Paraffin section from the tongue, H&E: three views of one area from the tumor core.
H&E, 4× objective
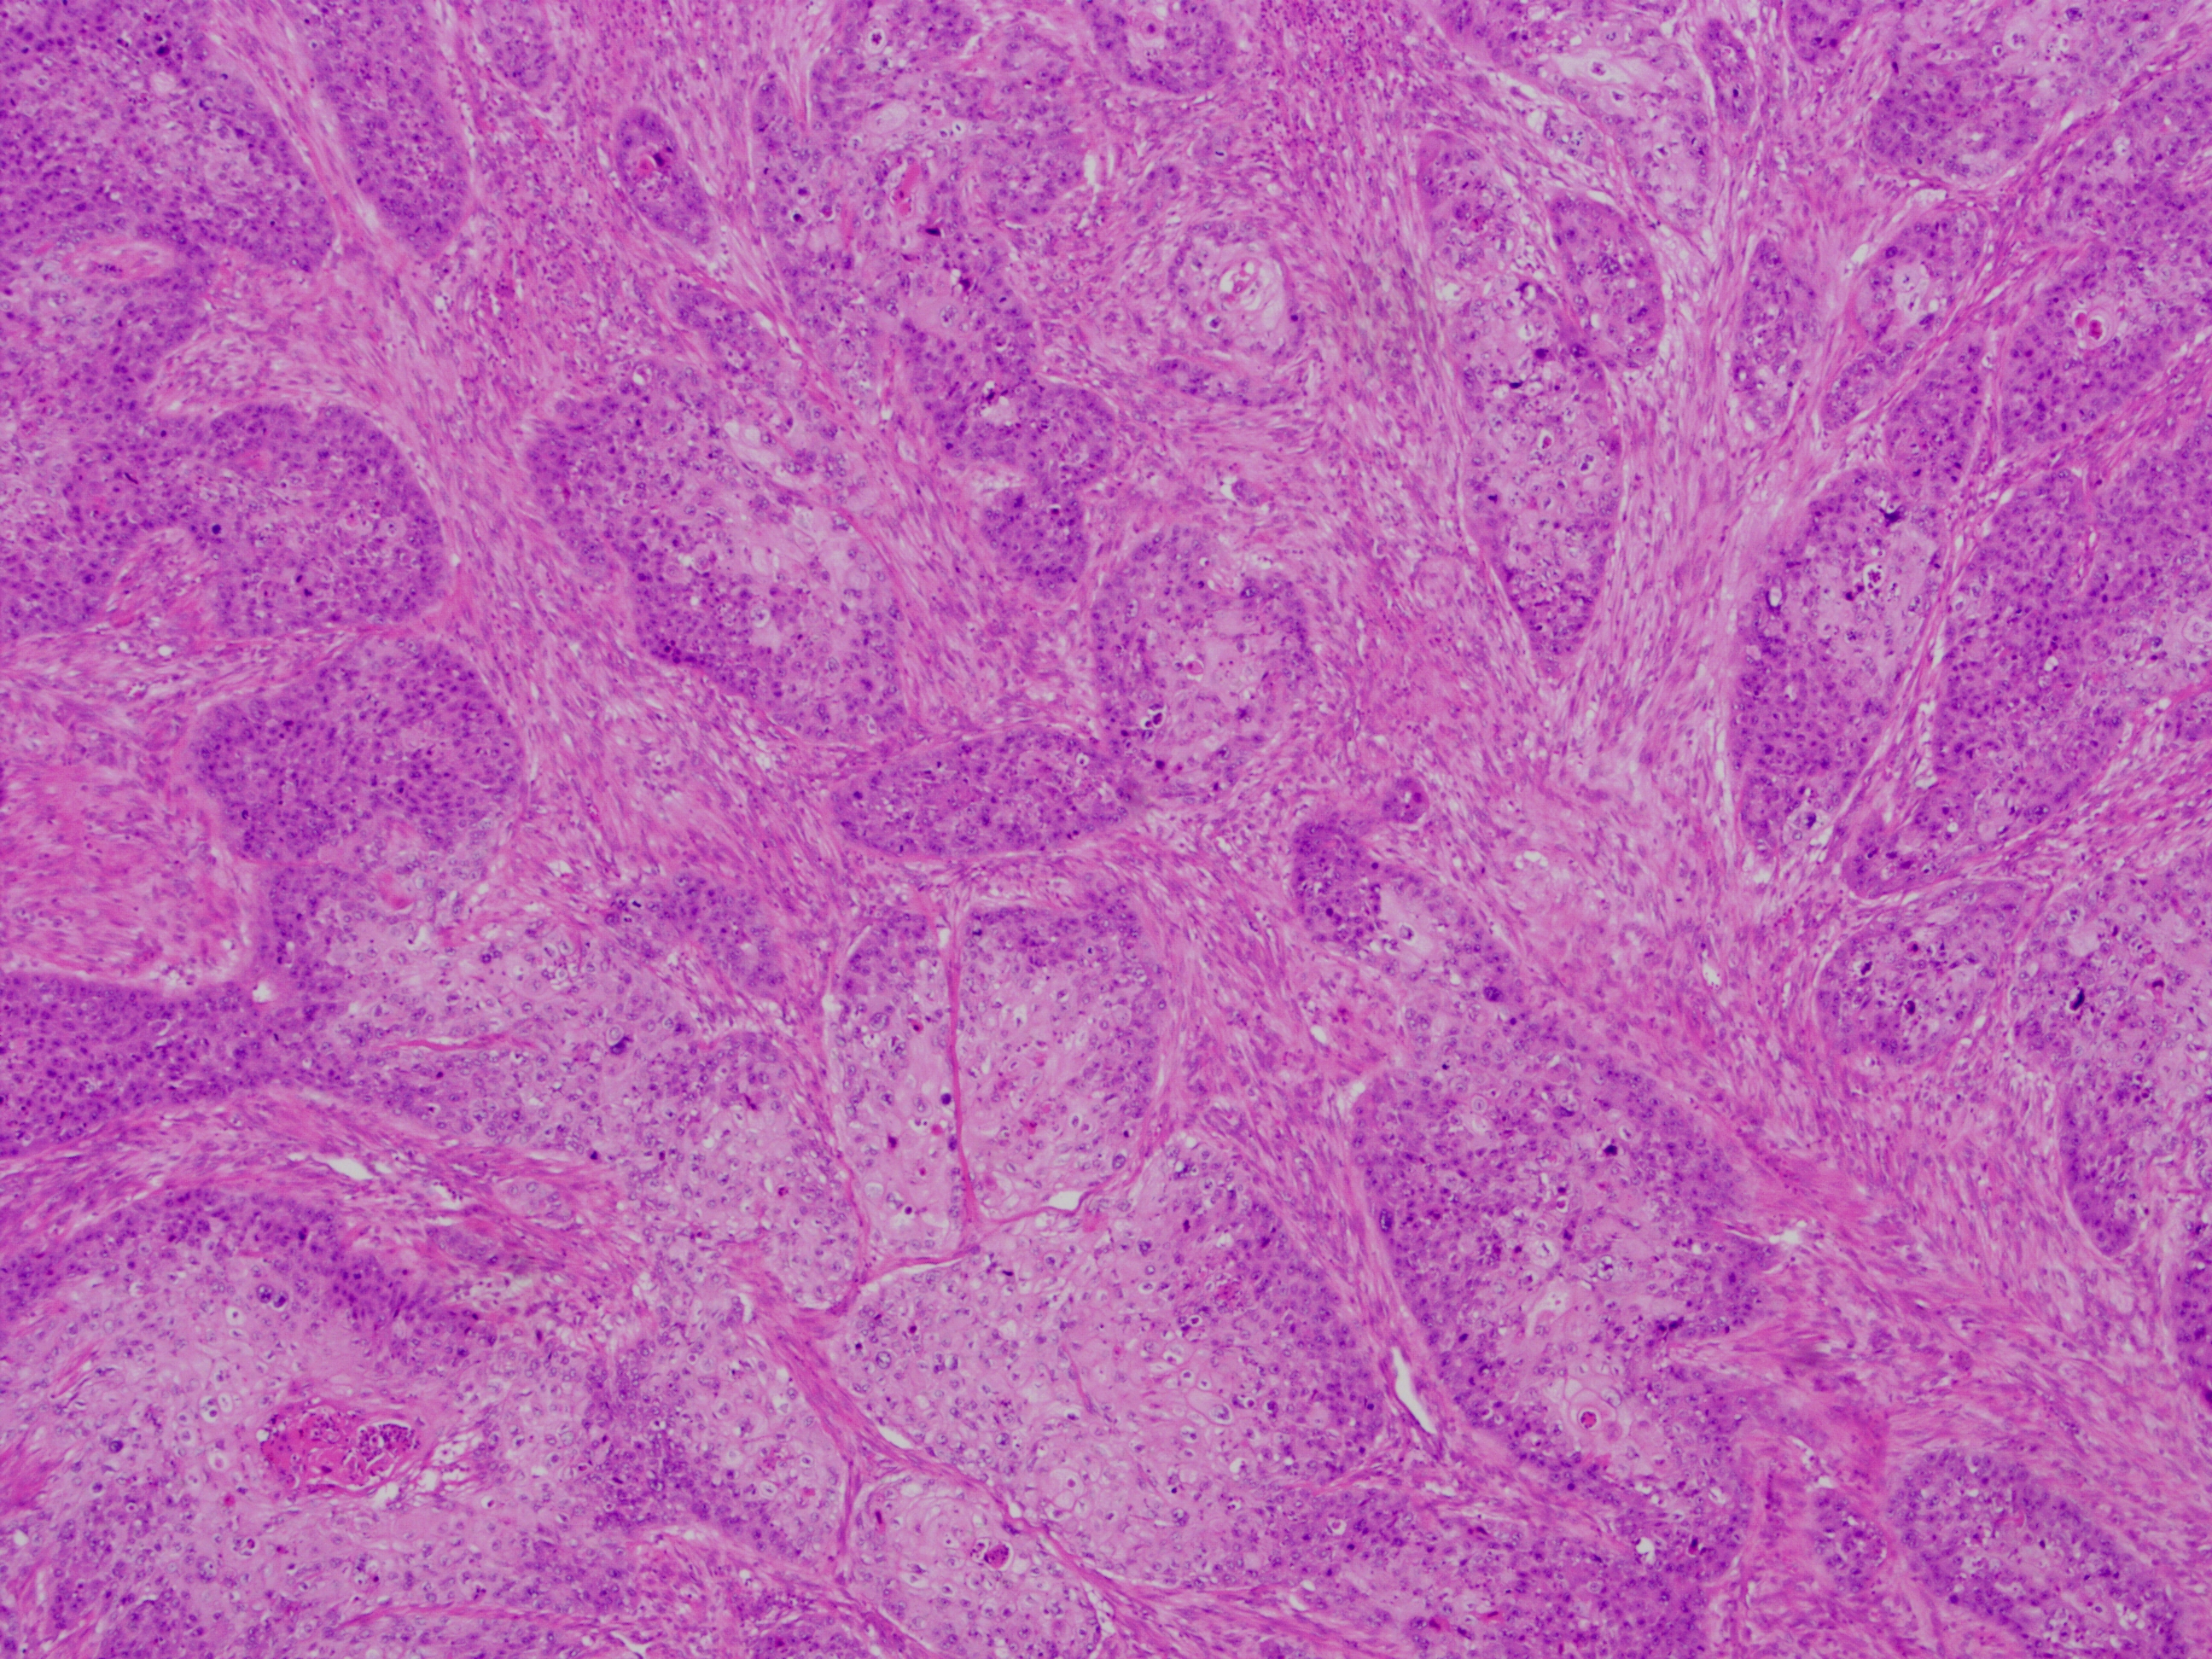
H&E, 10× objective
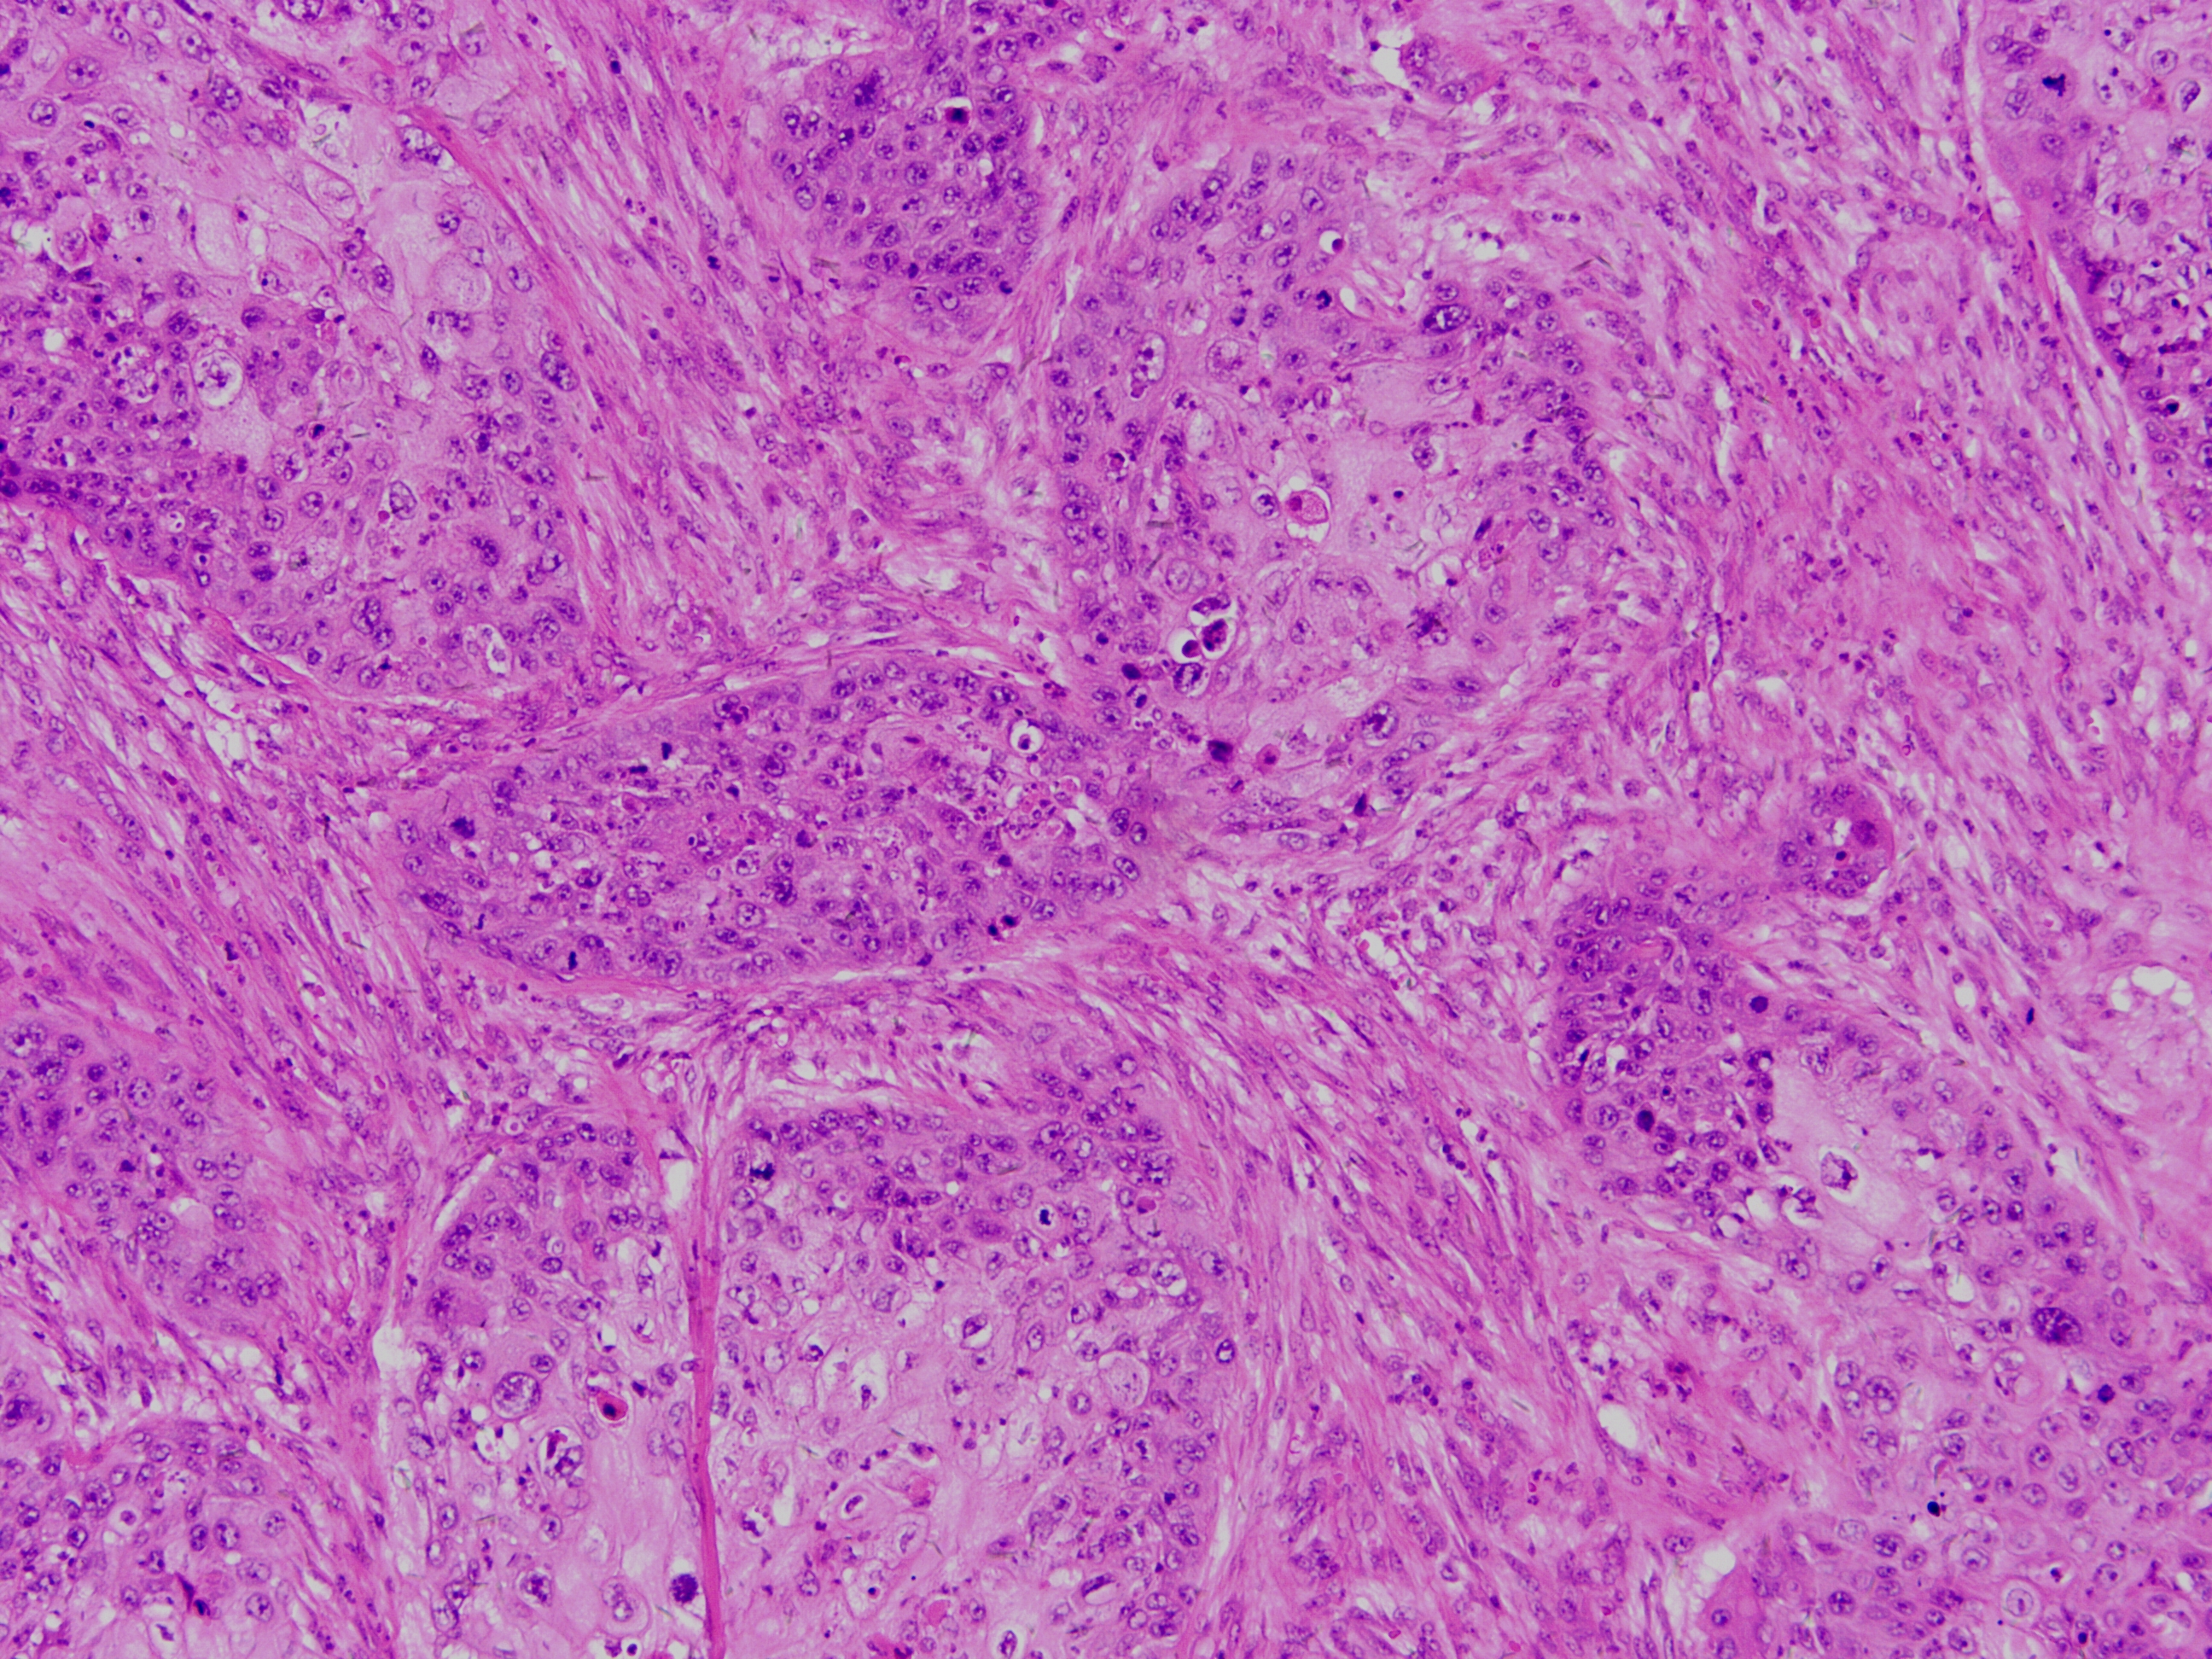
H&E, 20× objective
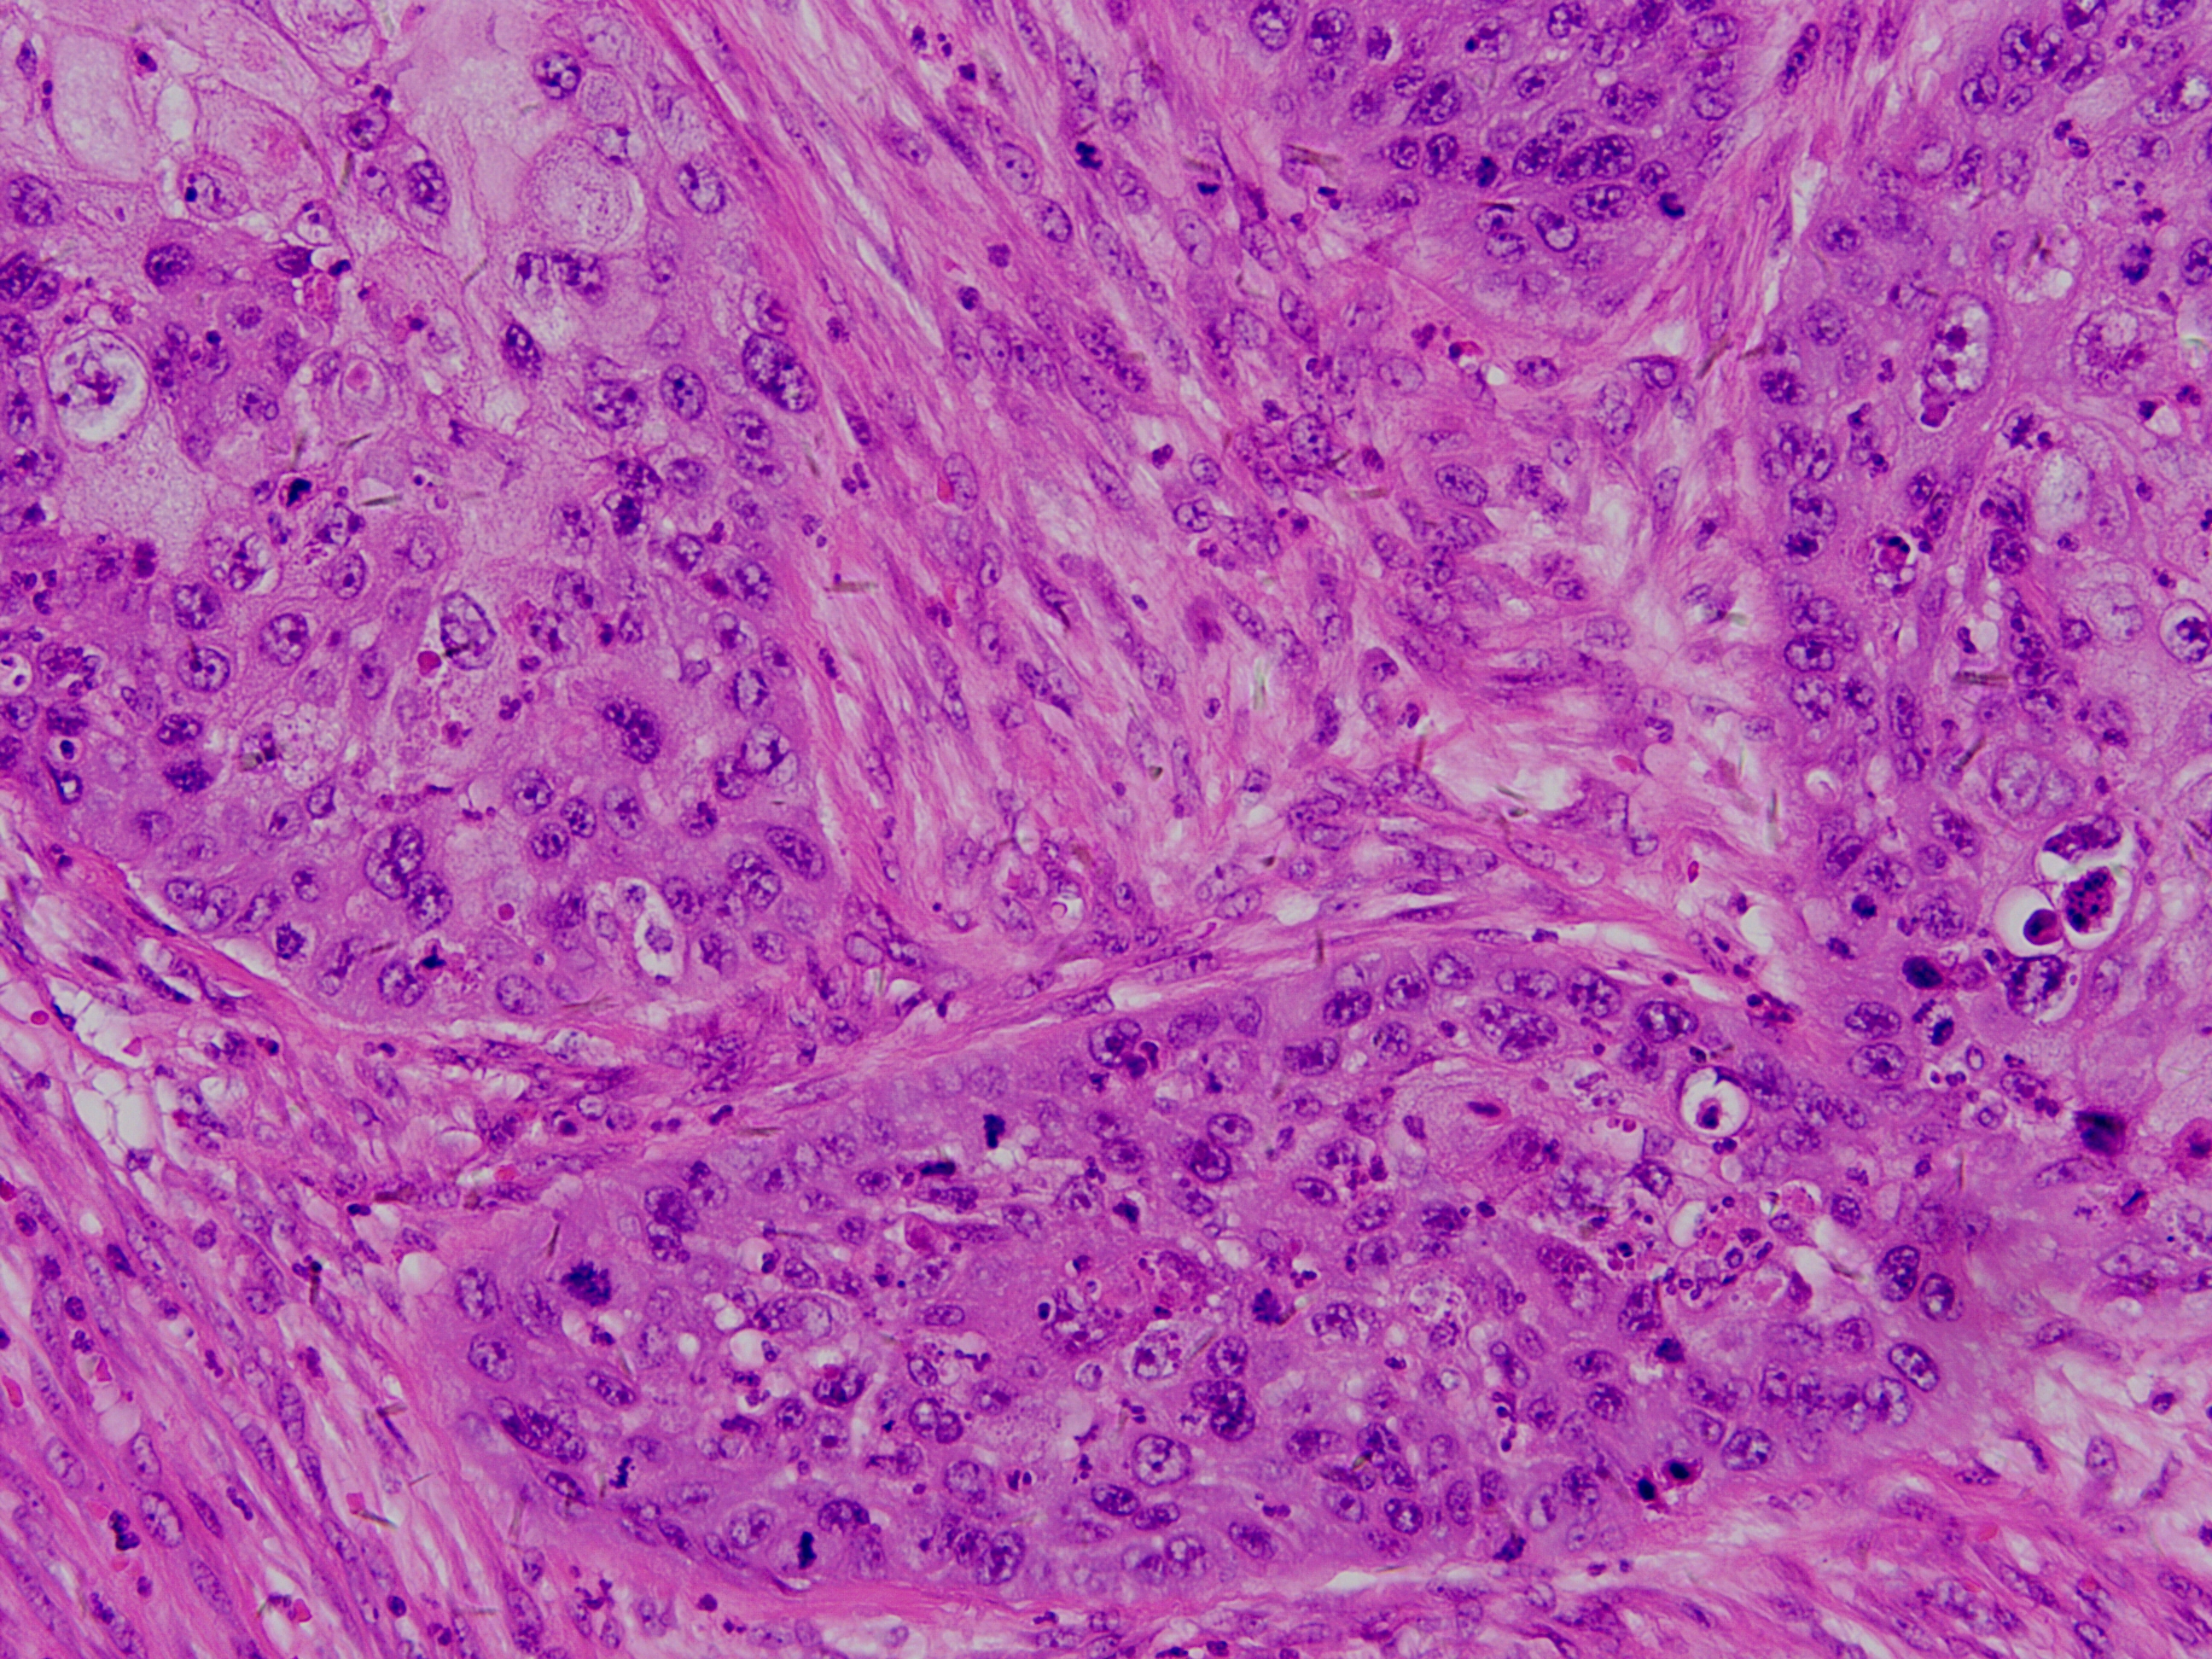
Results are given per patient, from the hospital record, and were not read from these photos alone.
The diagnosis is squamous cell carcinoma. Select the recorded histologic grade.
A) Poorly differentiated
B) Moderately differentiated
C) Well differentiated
Moderately differentiated (option B).
There is no record of perineural invasion, vascular invasion or lymph node metastasis. The record gives the surgical margin as negative.